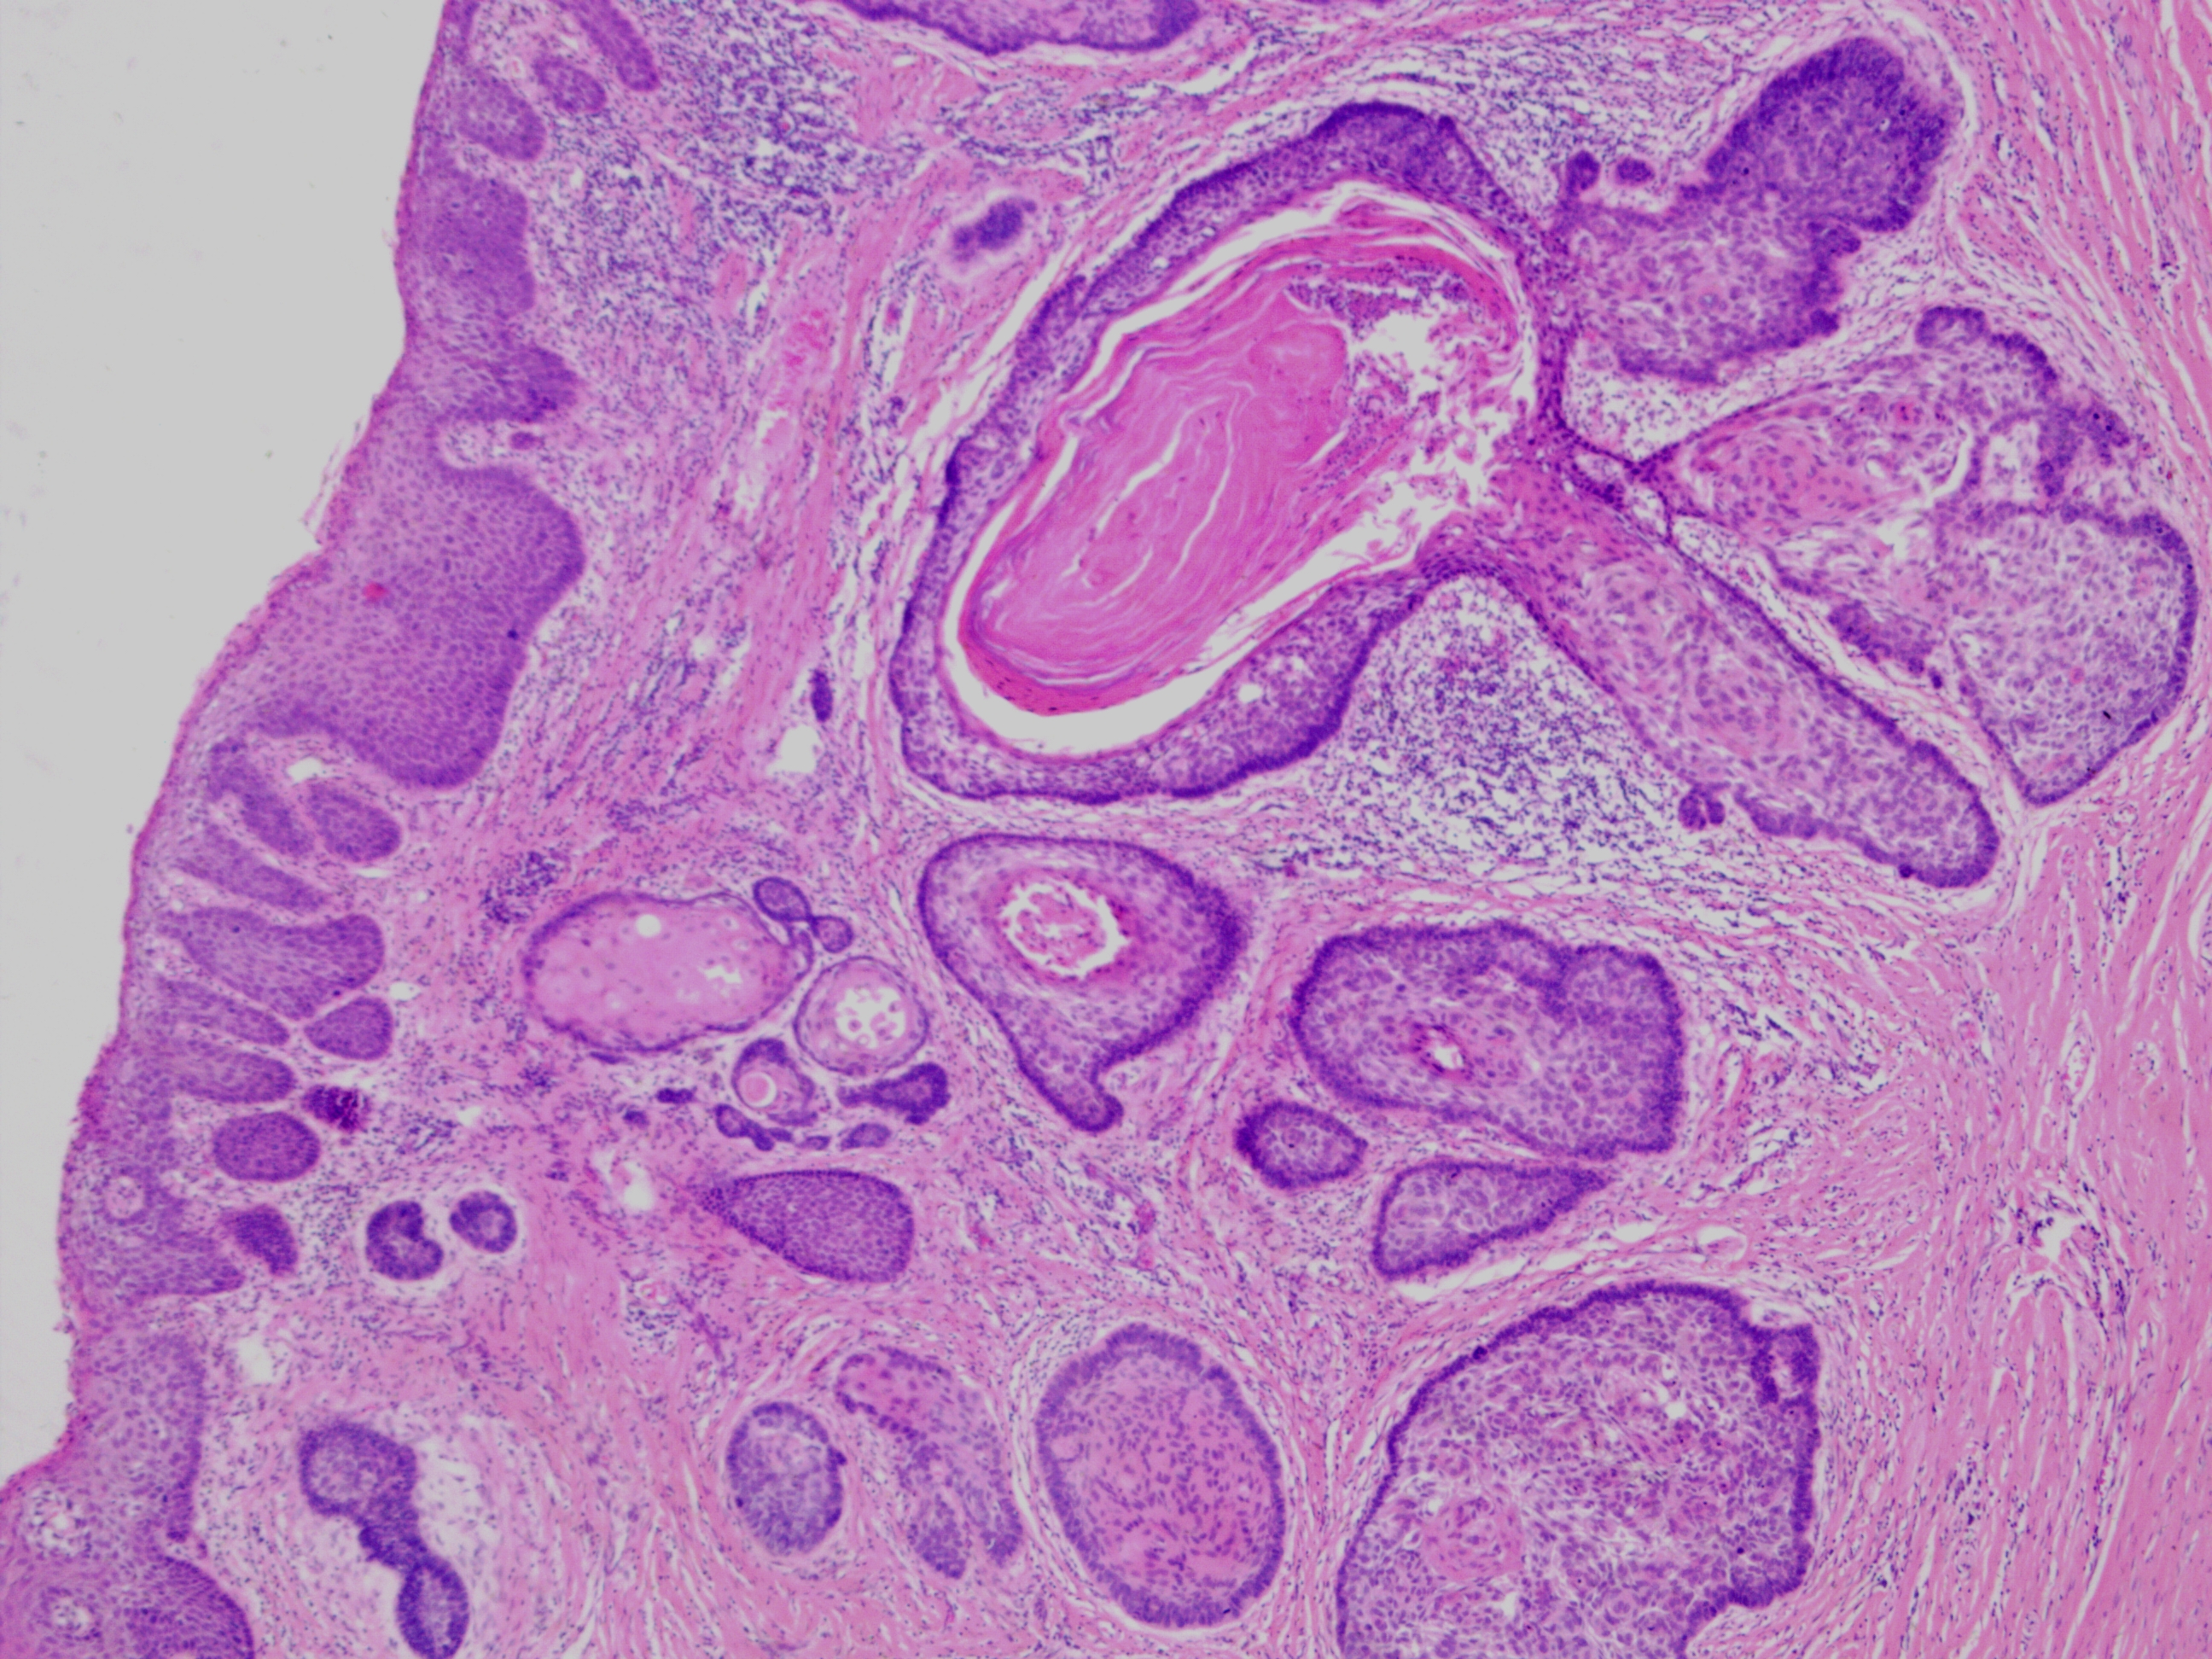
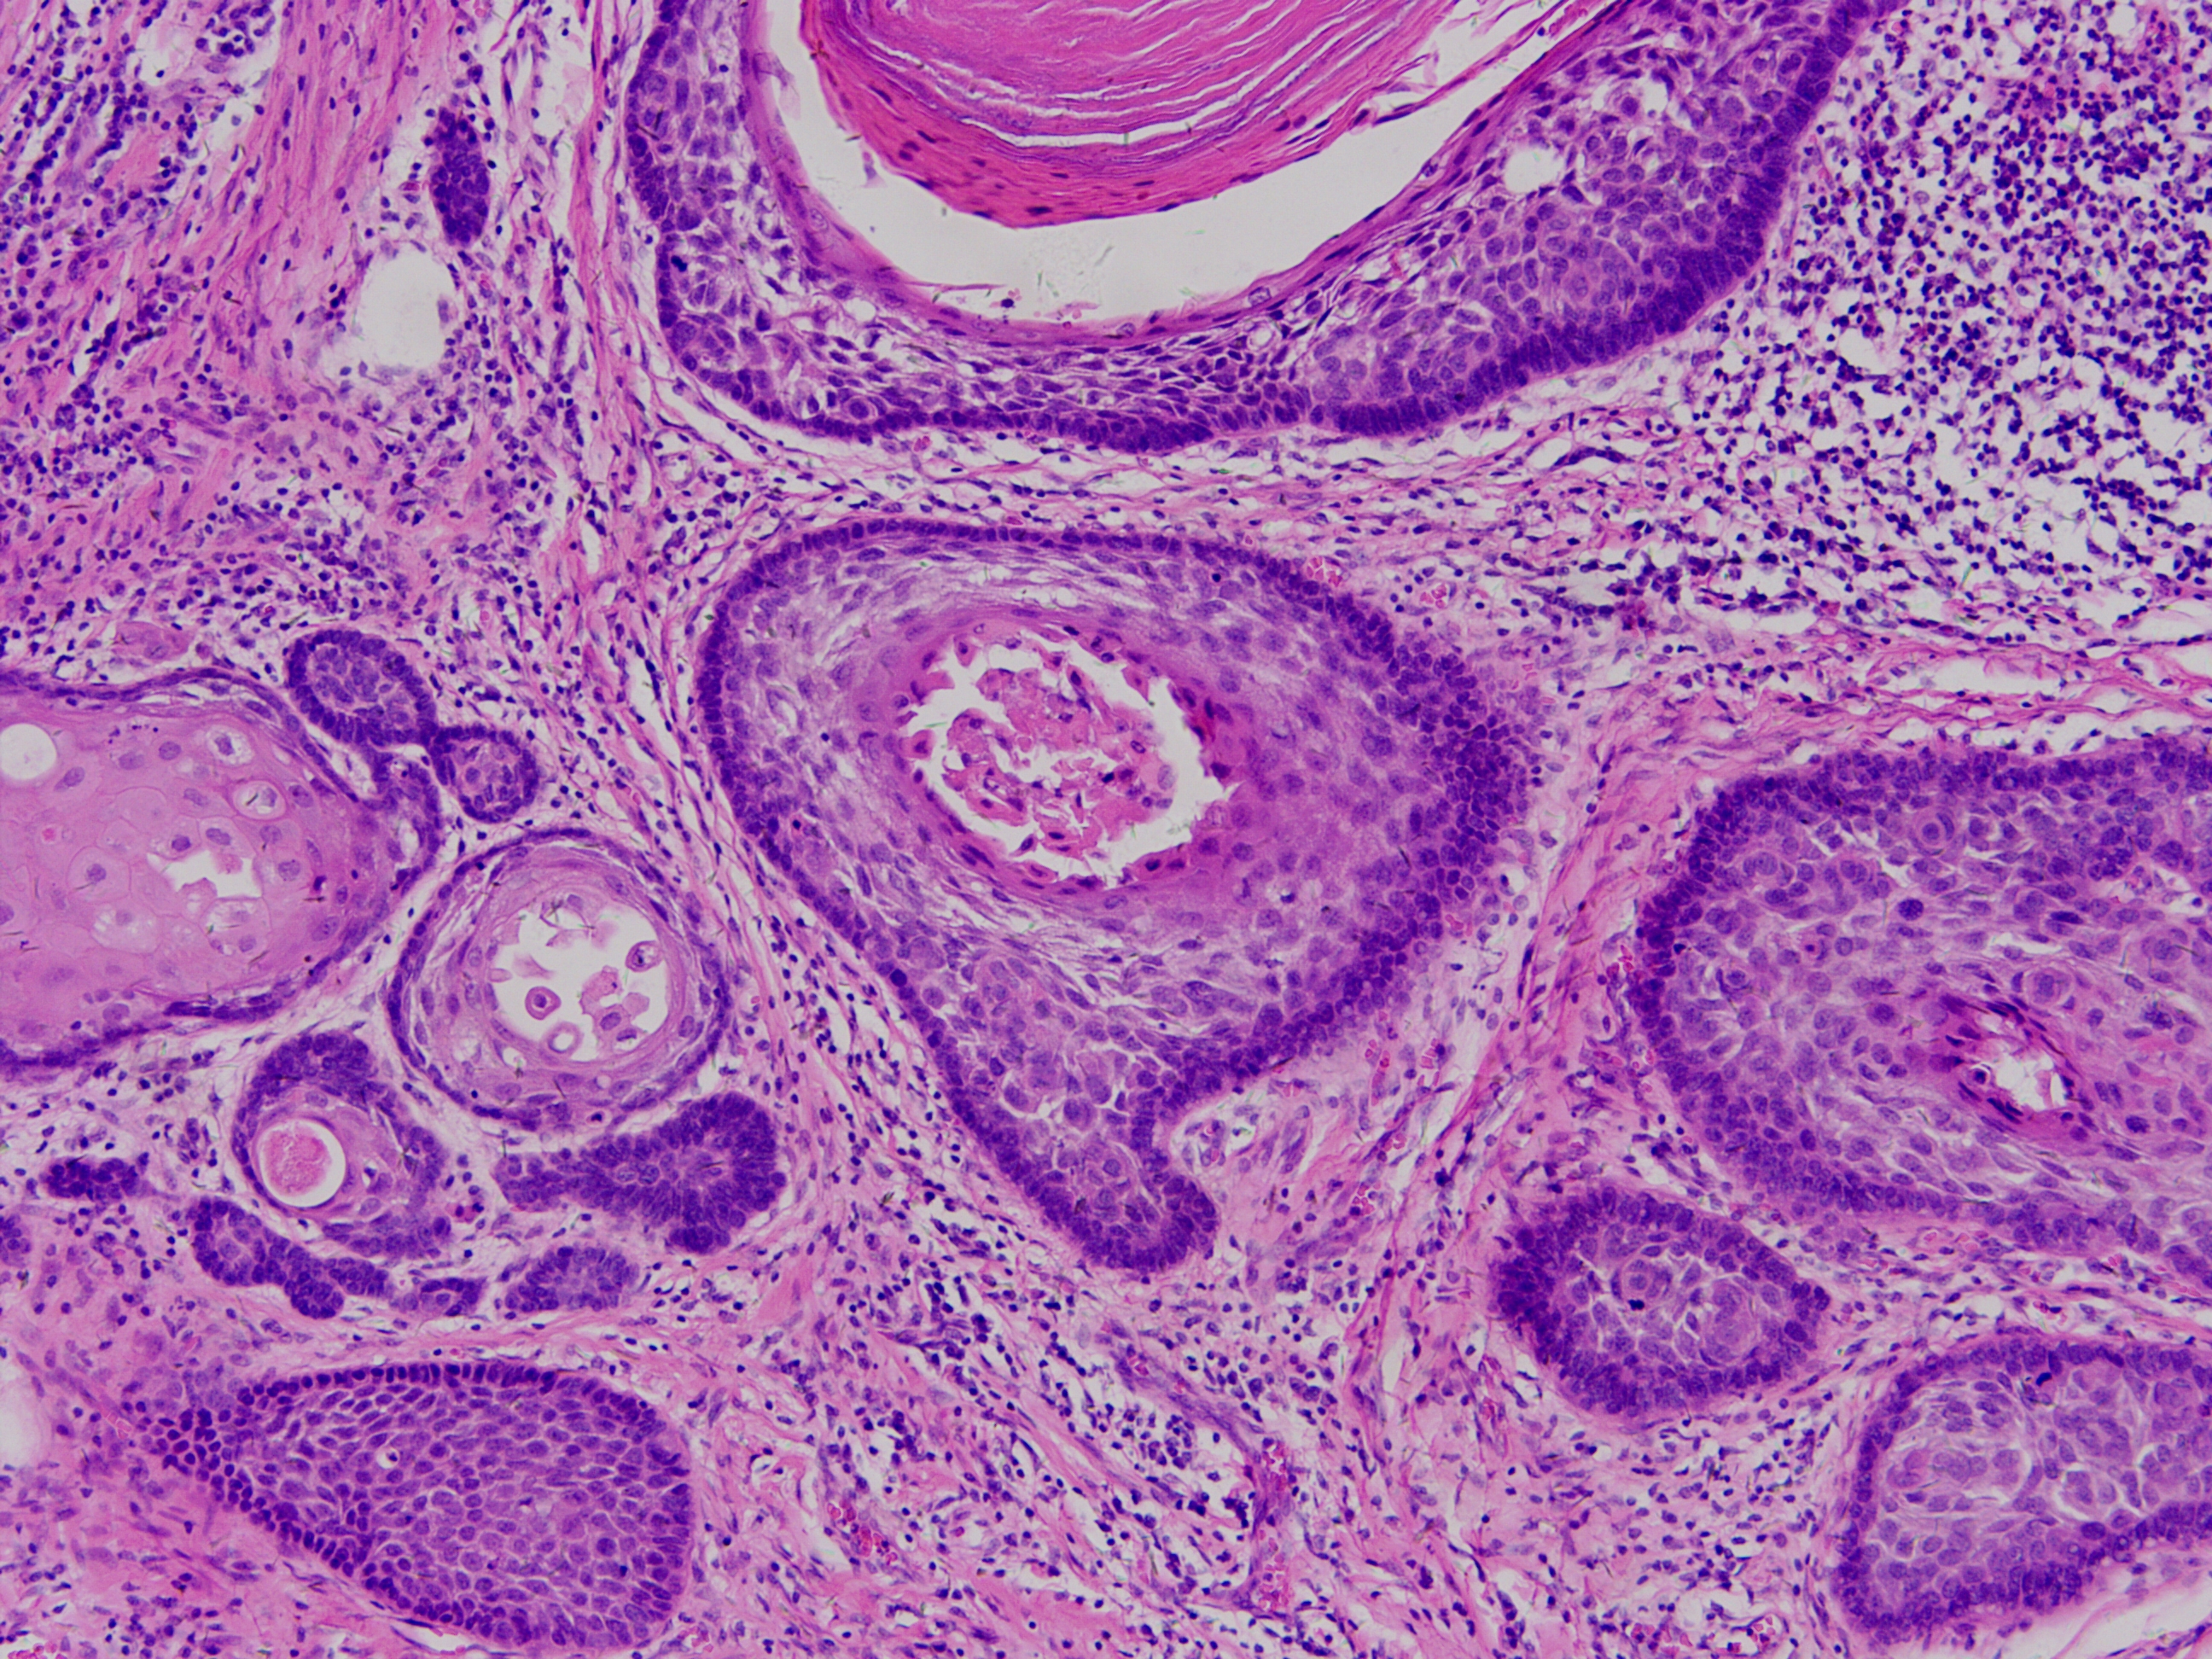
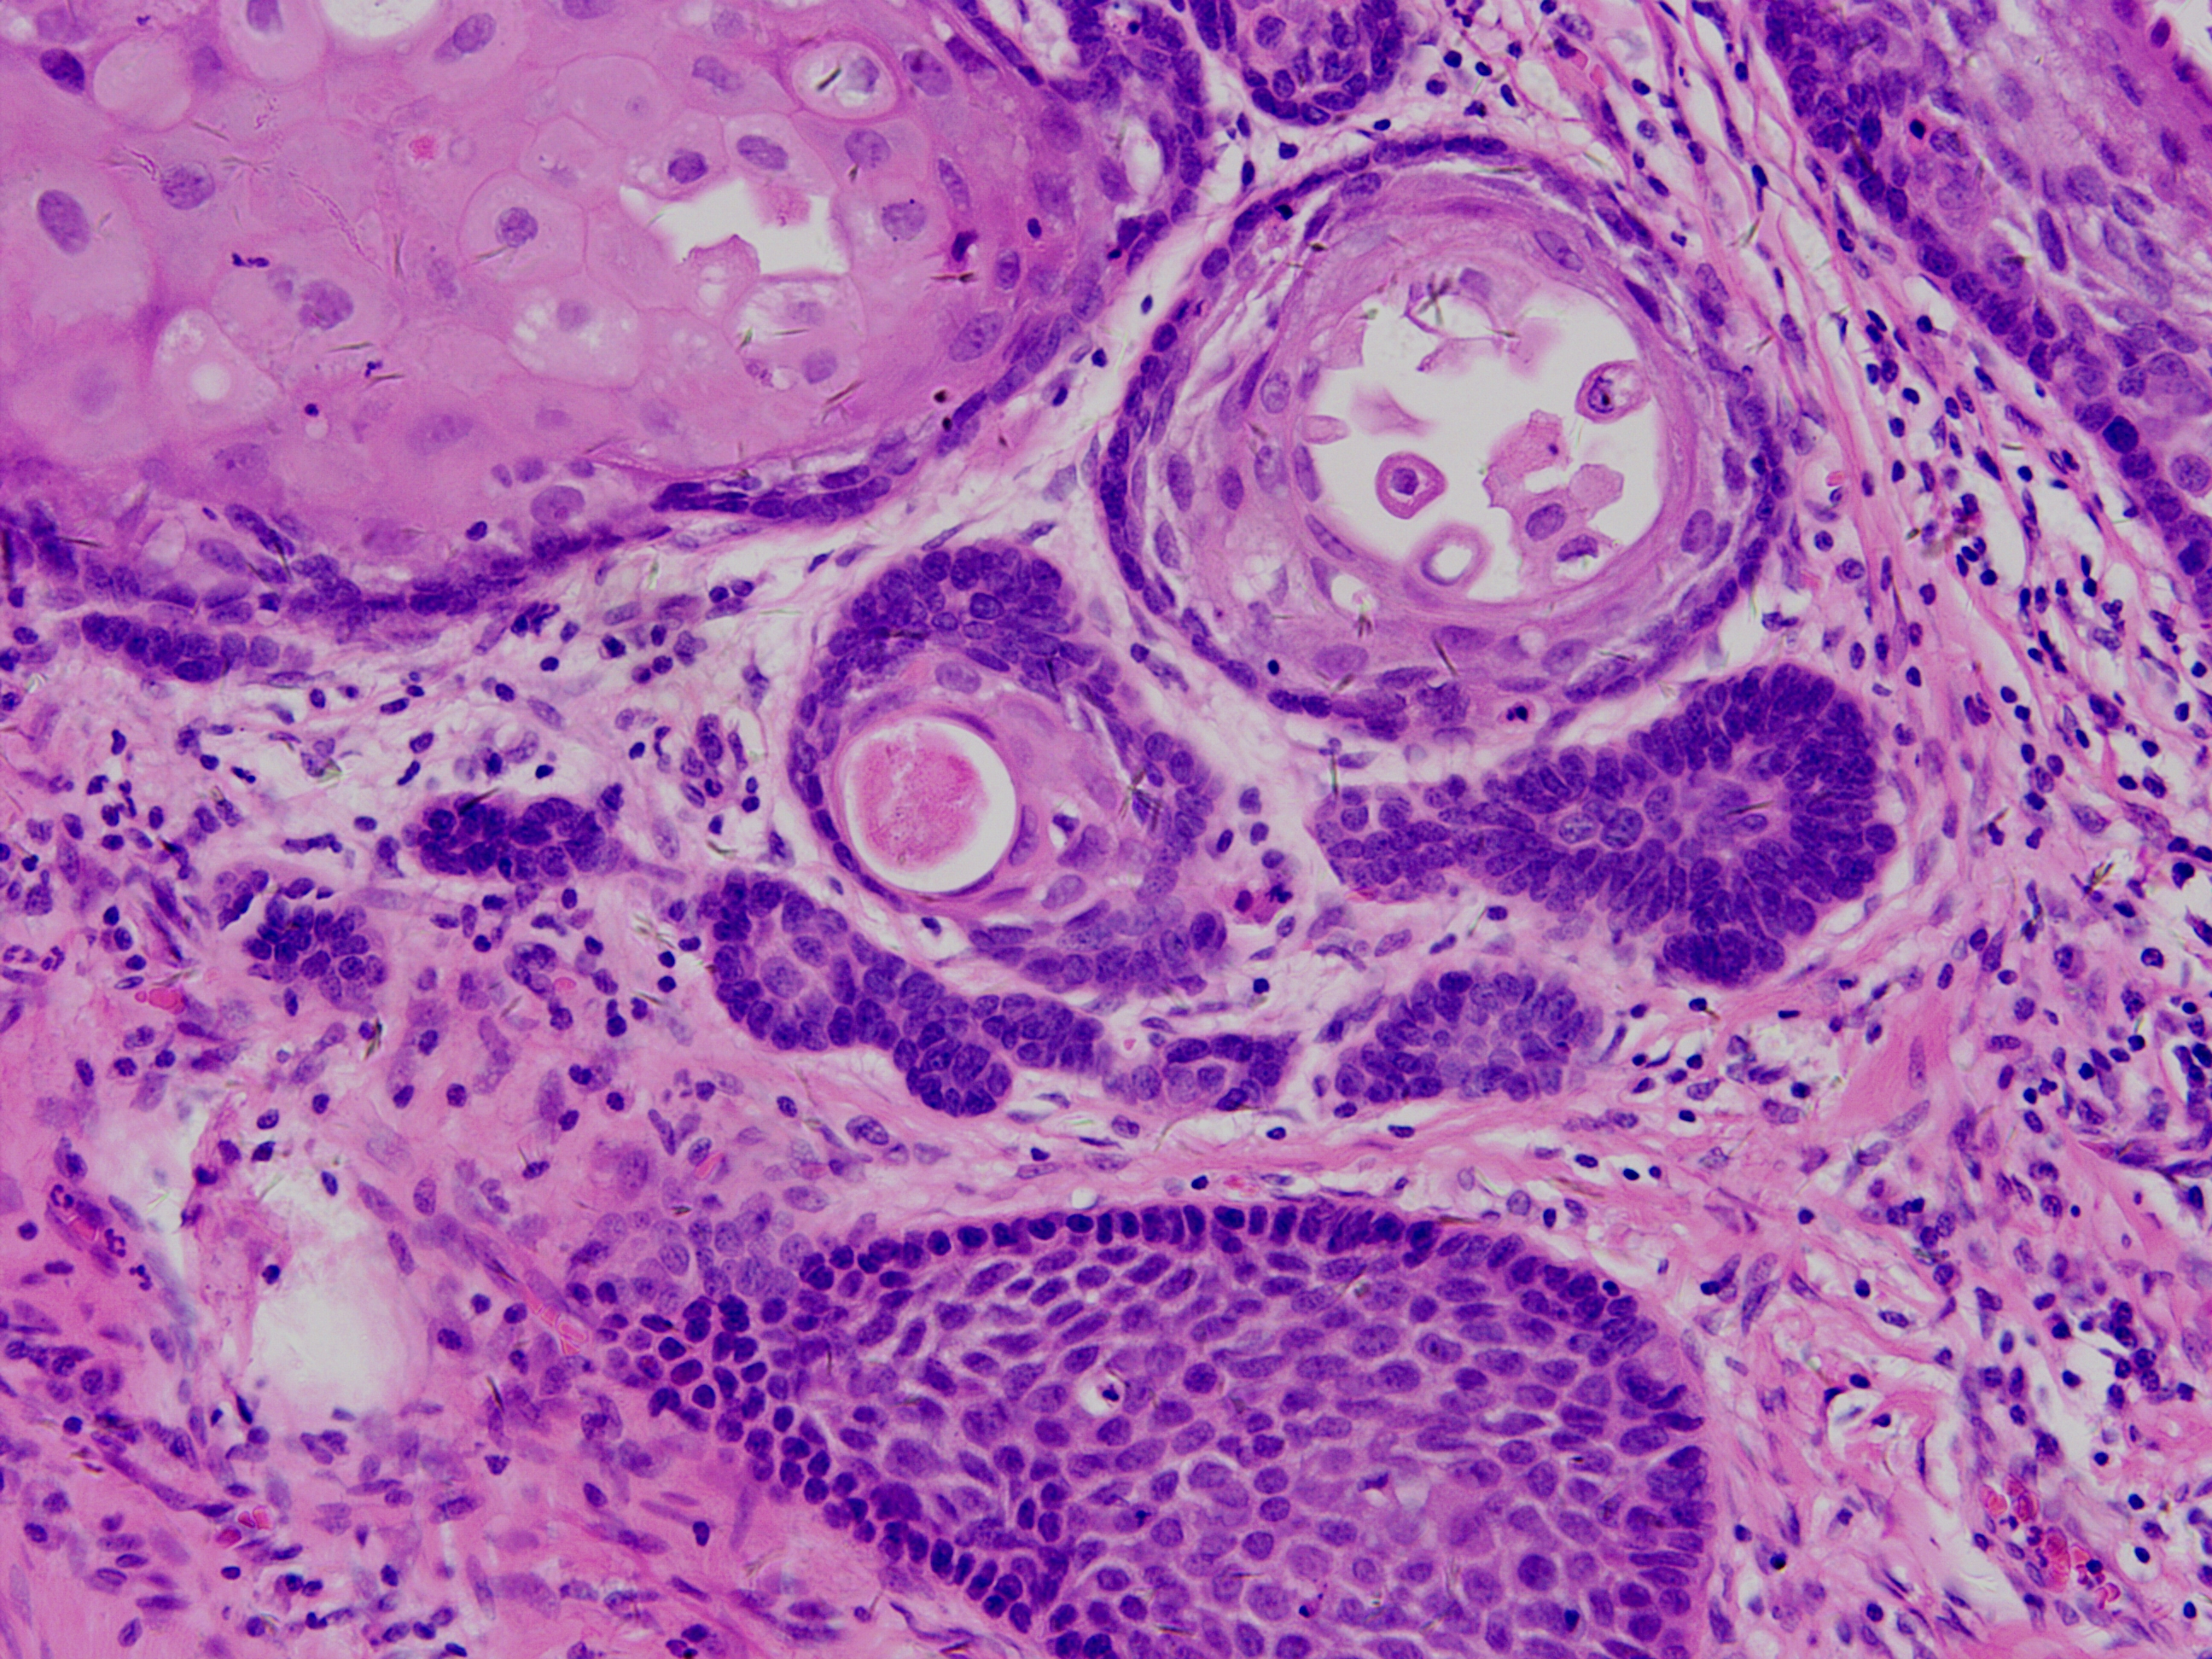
Formalin-fixed, paraffin-embedded tissue from the tongue, stained with H&E; three views of one area from the tumor at original magnifications of x40, x100 and x200, in that order.
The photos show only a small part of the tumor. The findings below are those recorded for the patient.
The recorded diagnosis is moderately differentiated oral squamous cell carcinoma. The record does not list perineural invasion, vascular invasion or metastasis to head and neck lymph nodes. The resection margin was recorded as clear of tumor.